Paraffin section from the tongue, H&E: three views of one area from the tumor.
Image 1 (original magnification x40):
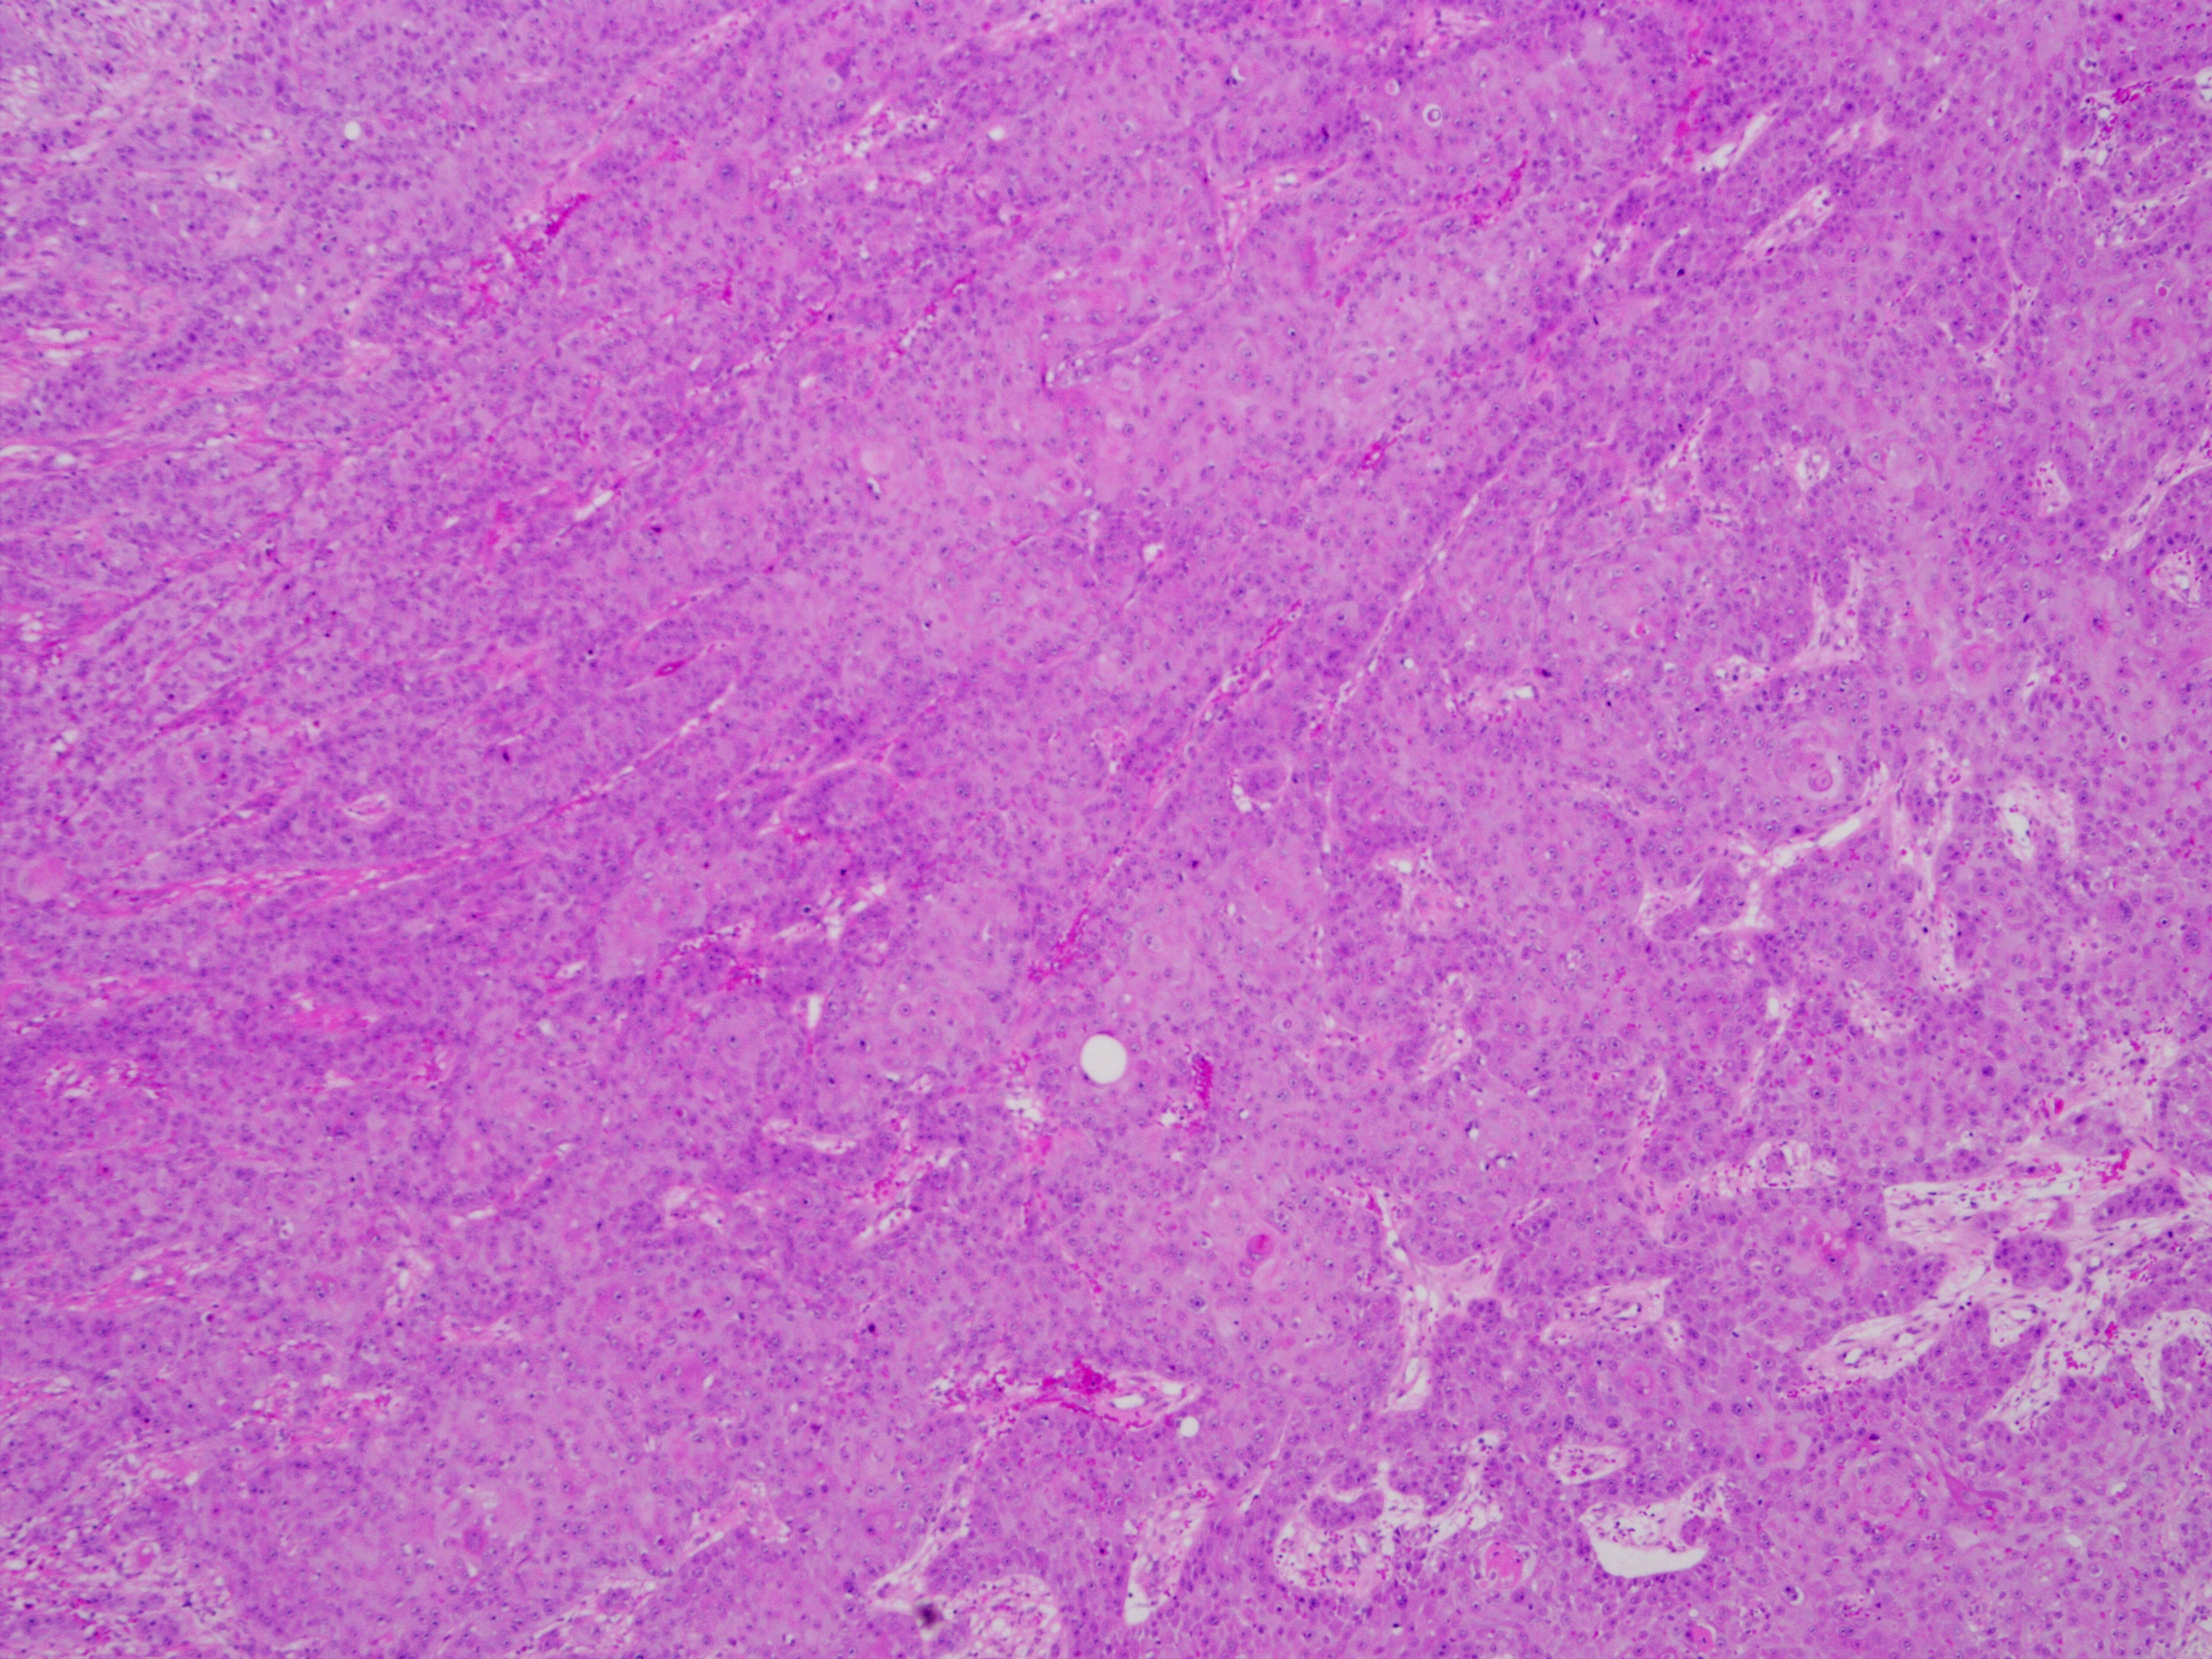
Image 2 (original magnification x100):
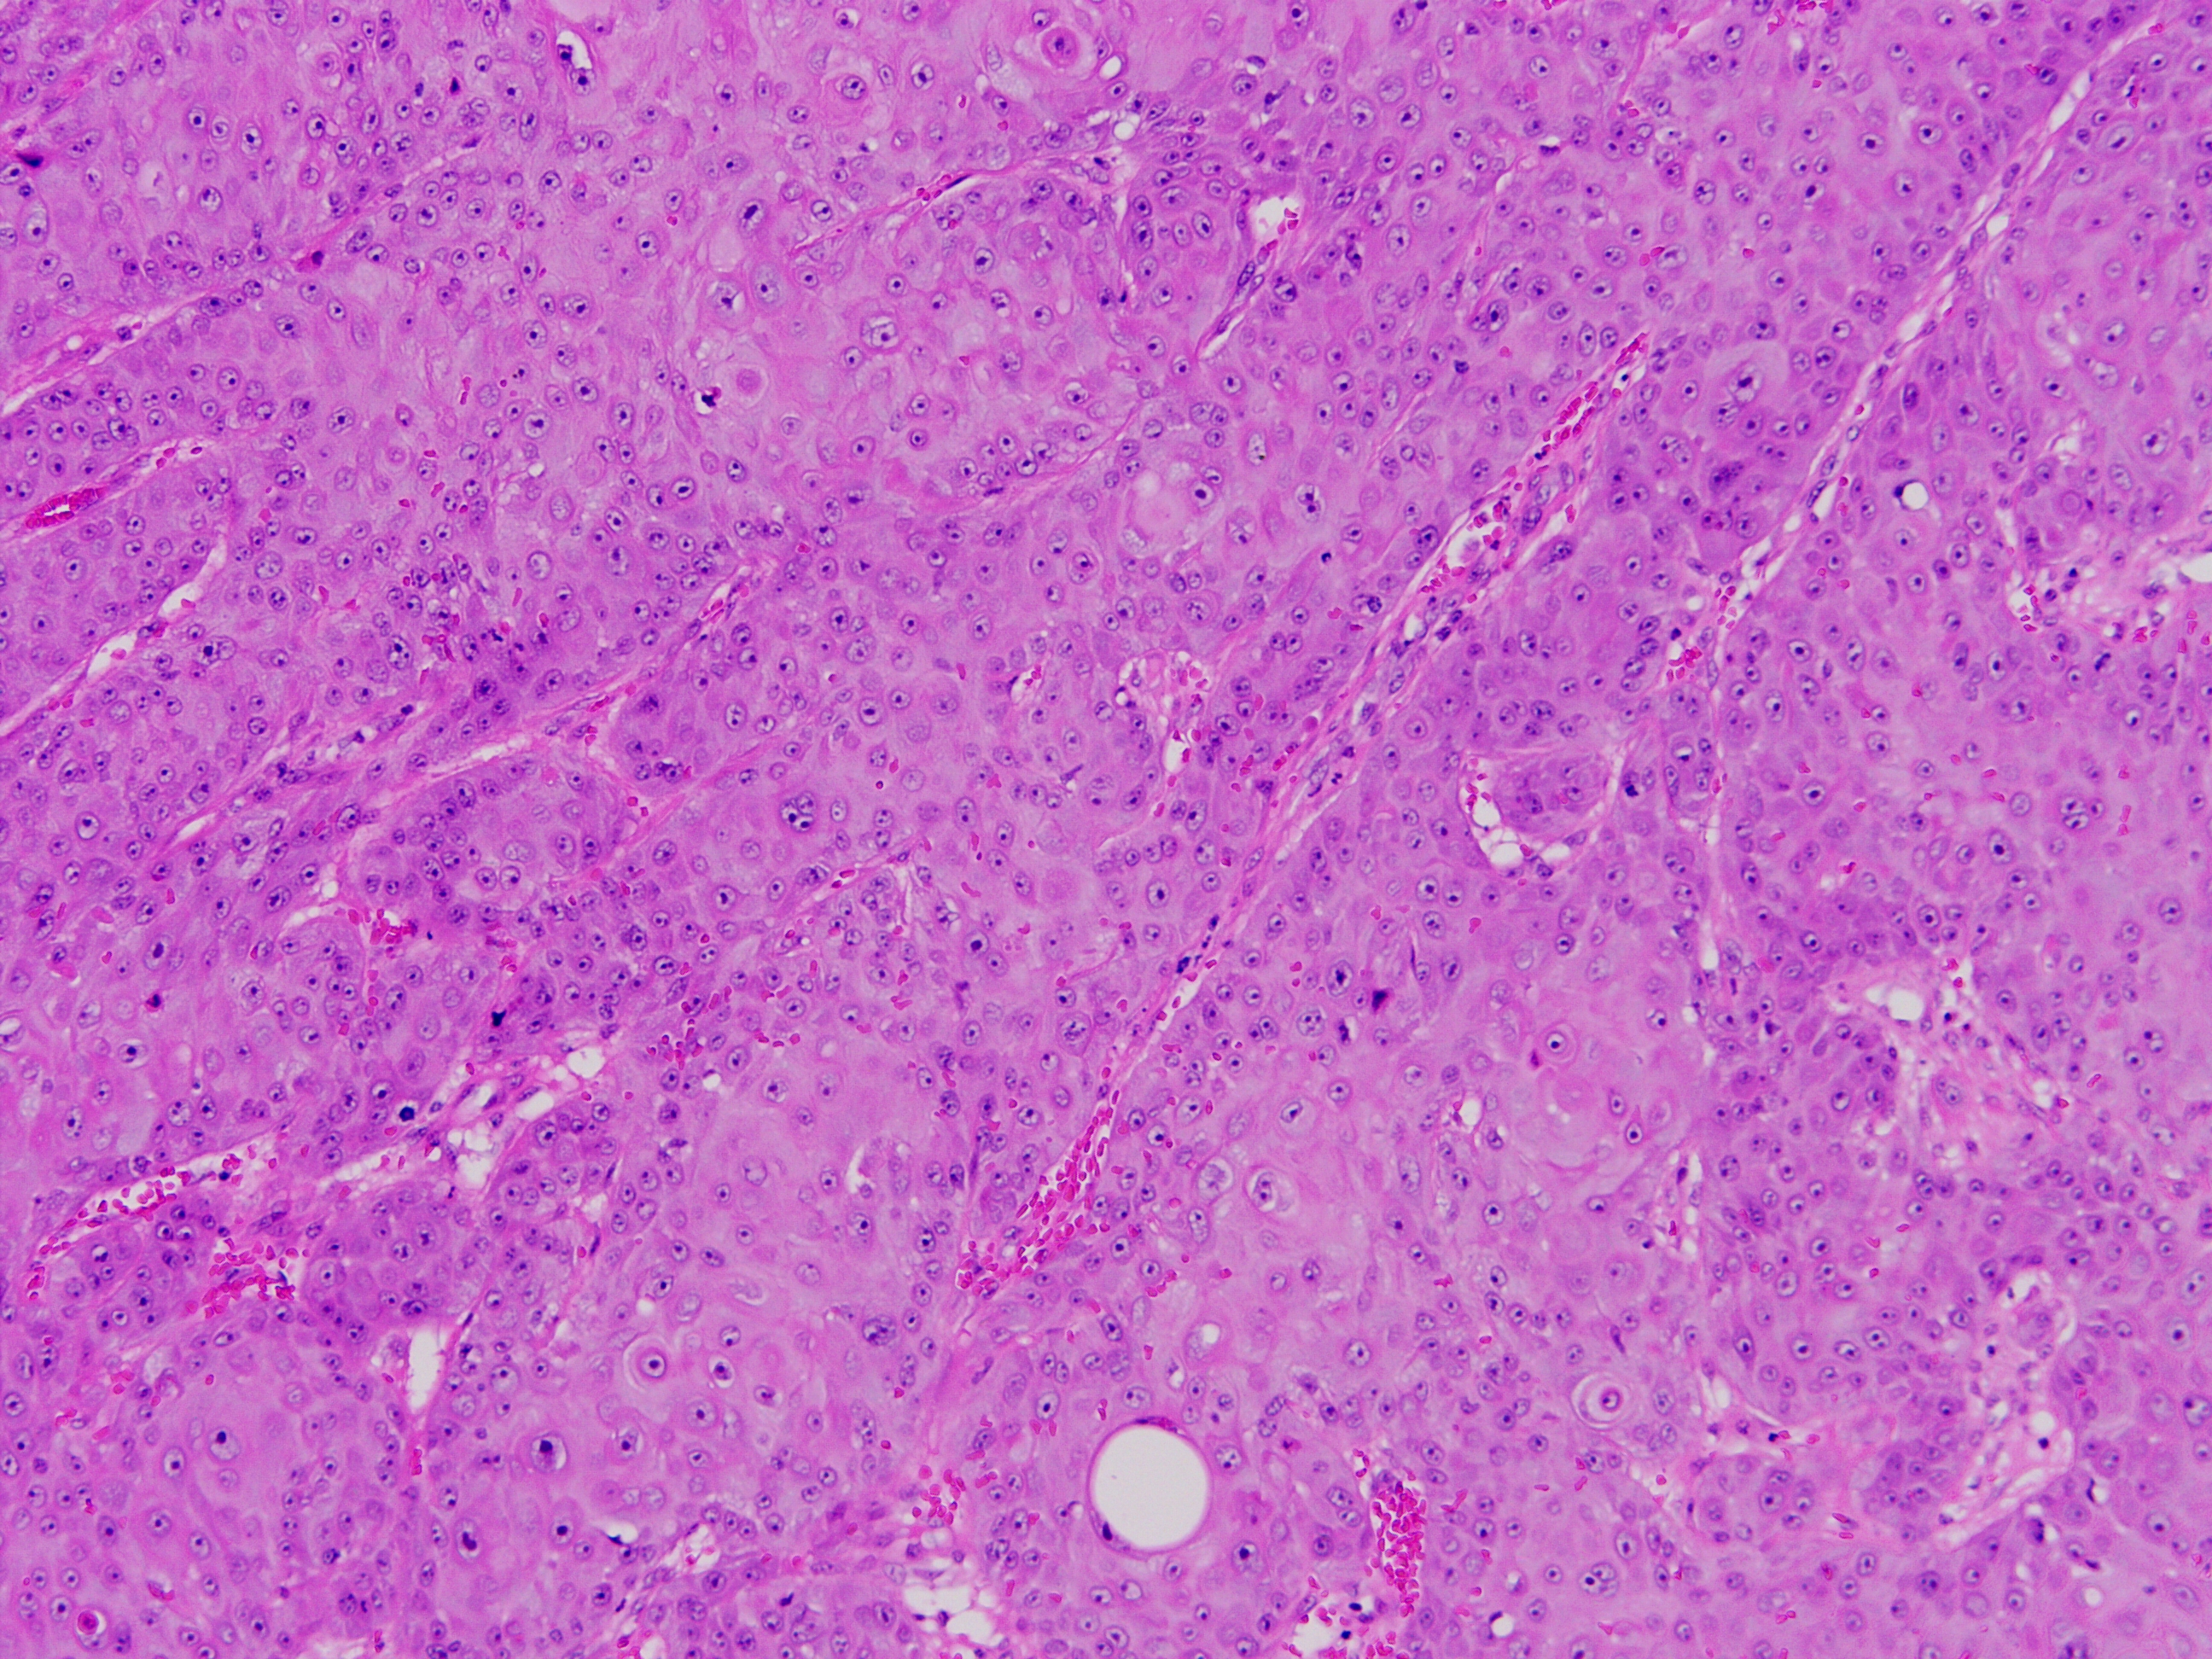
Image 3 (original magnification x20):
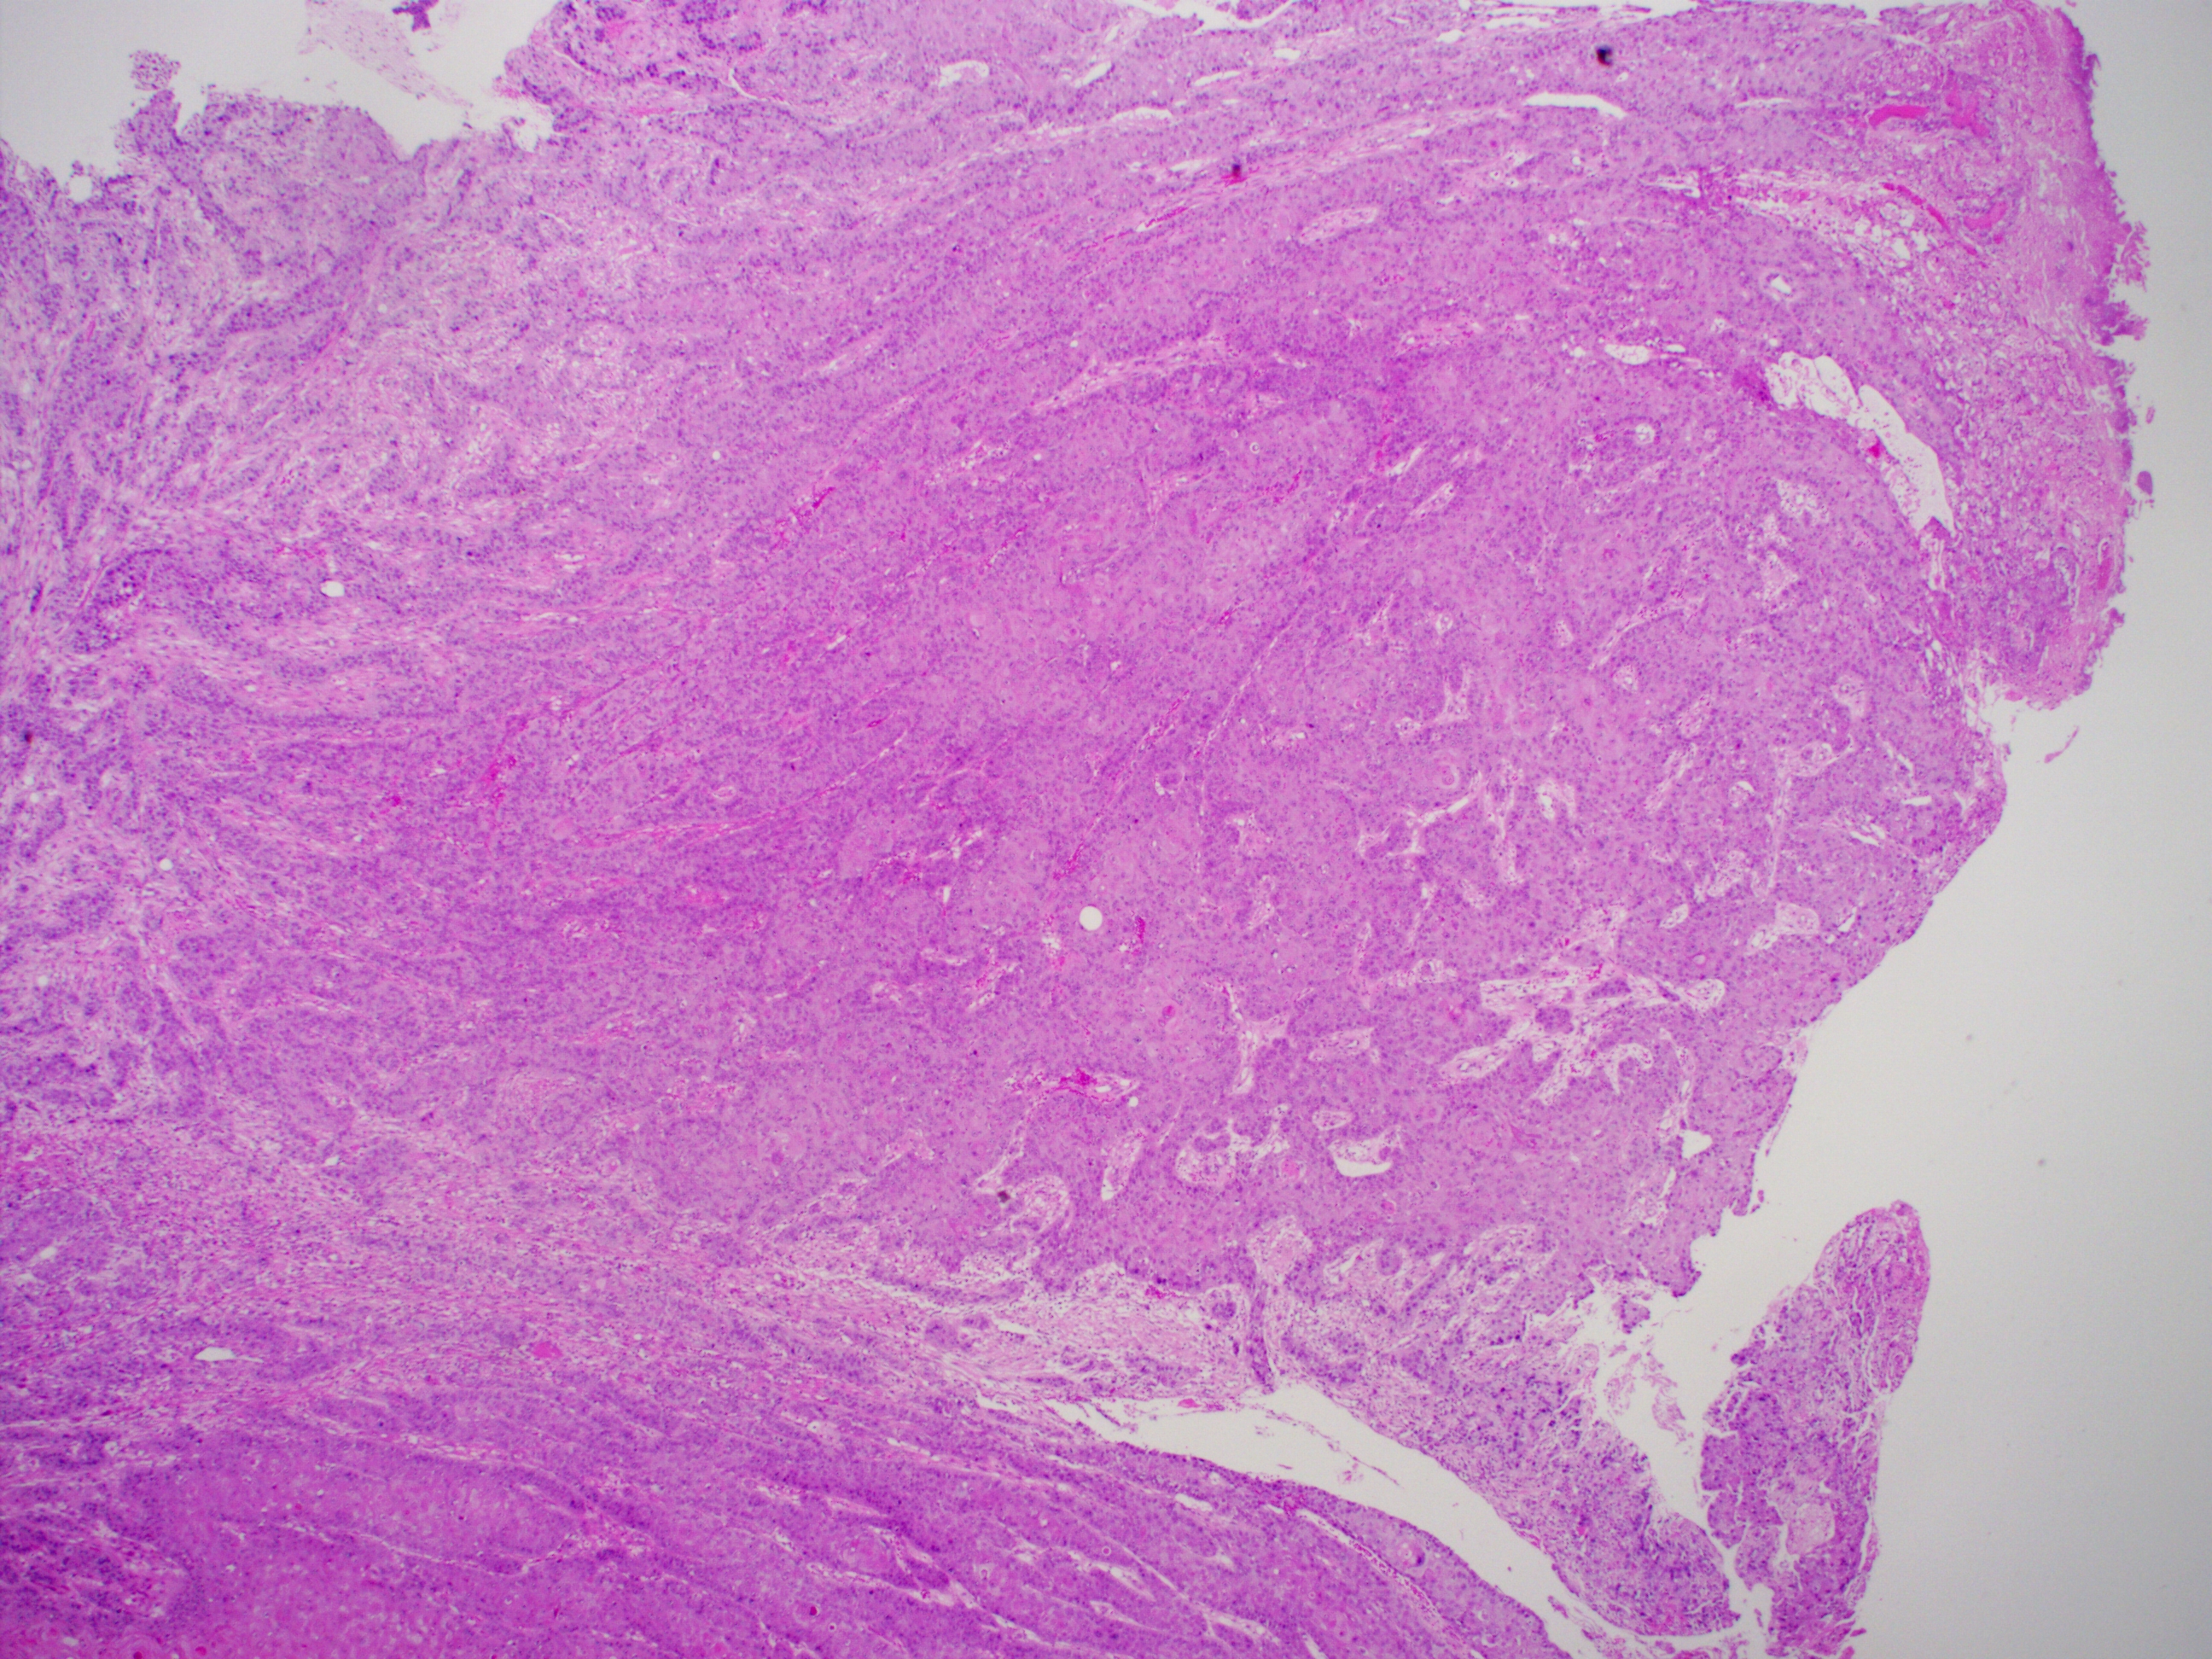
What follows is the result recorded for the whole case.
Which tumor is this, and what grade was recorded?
Well differentiated squamous cell carcinoma of the tongue.